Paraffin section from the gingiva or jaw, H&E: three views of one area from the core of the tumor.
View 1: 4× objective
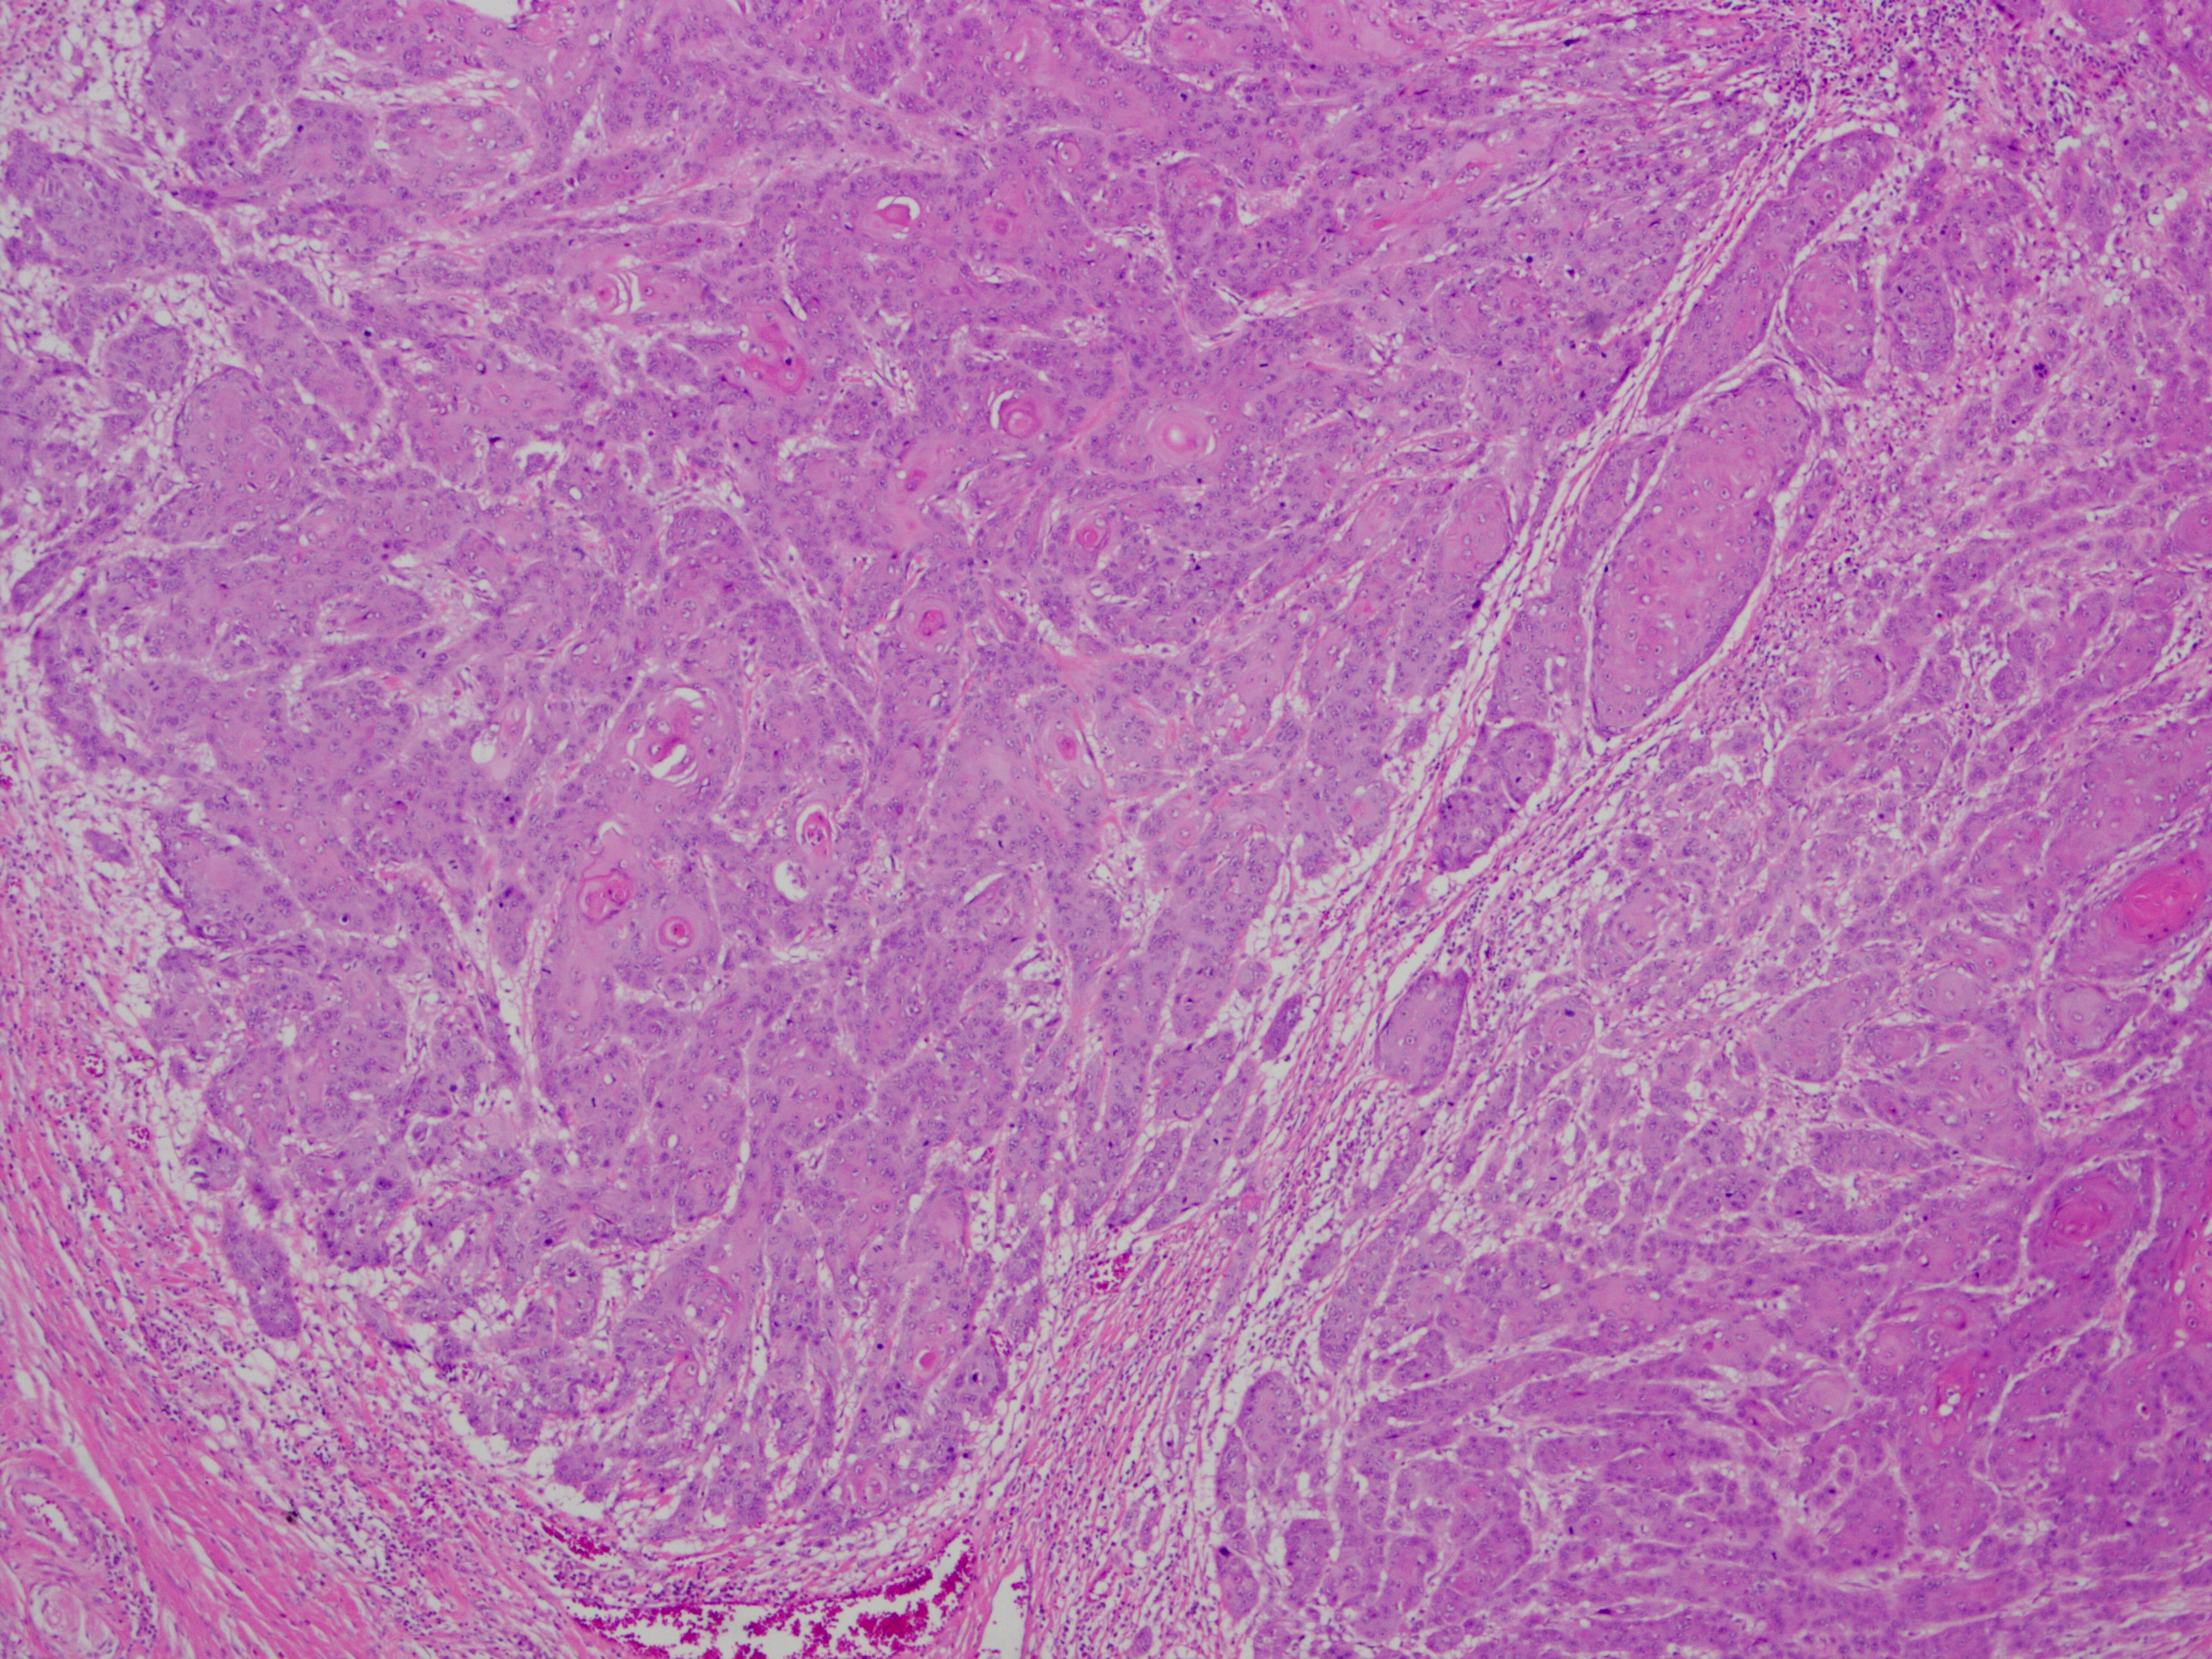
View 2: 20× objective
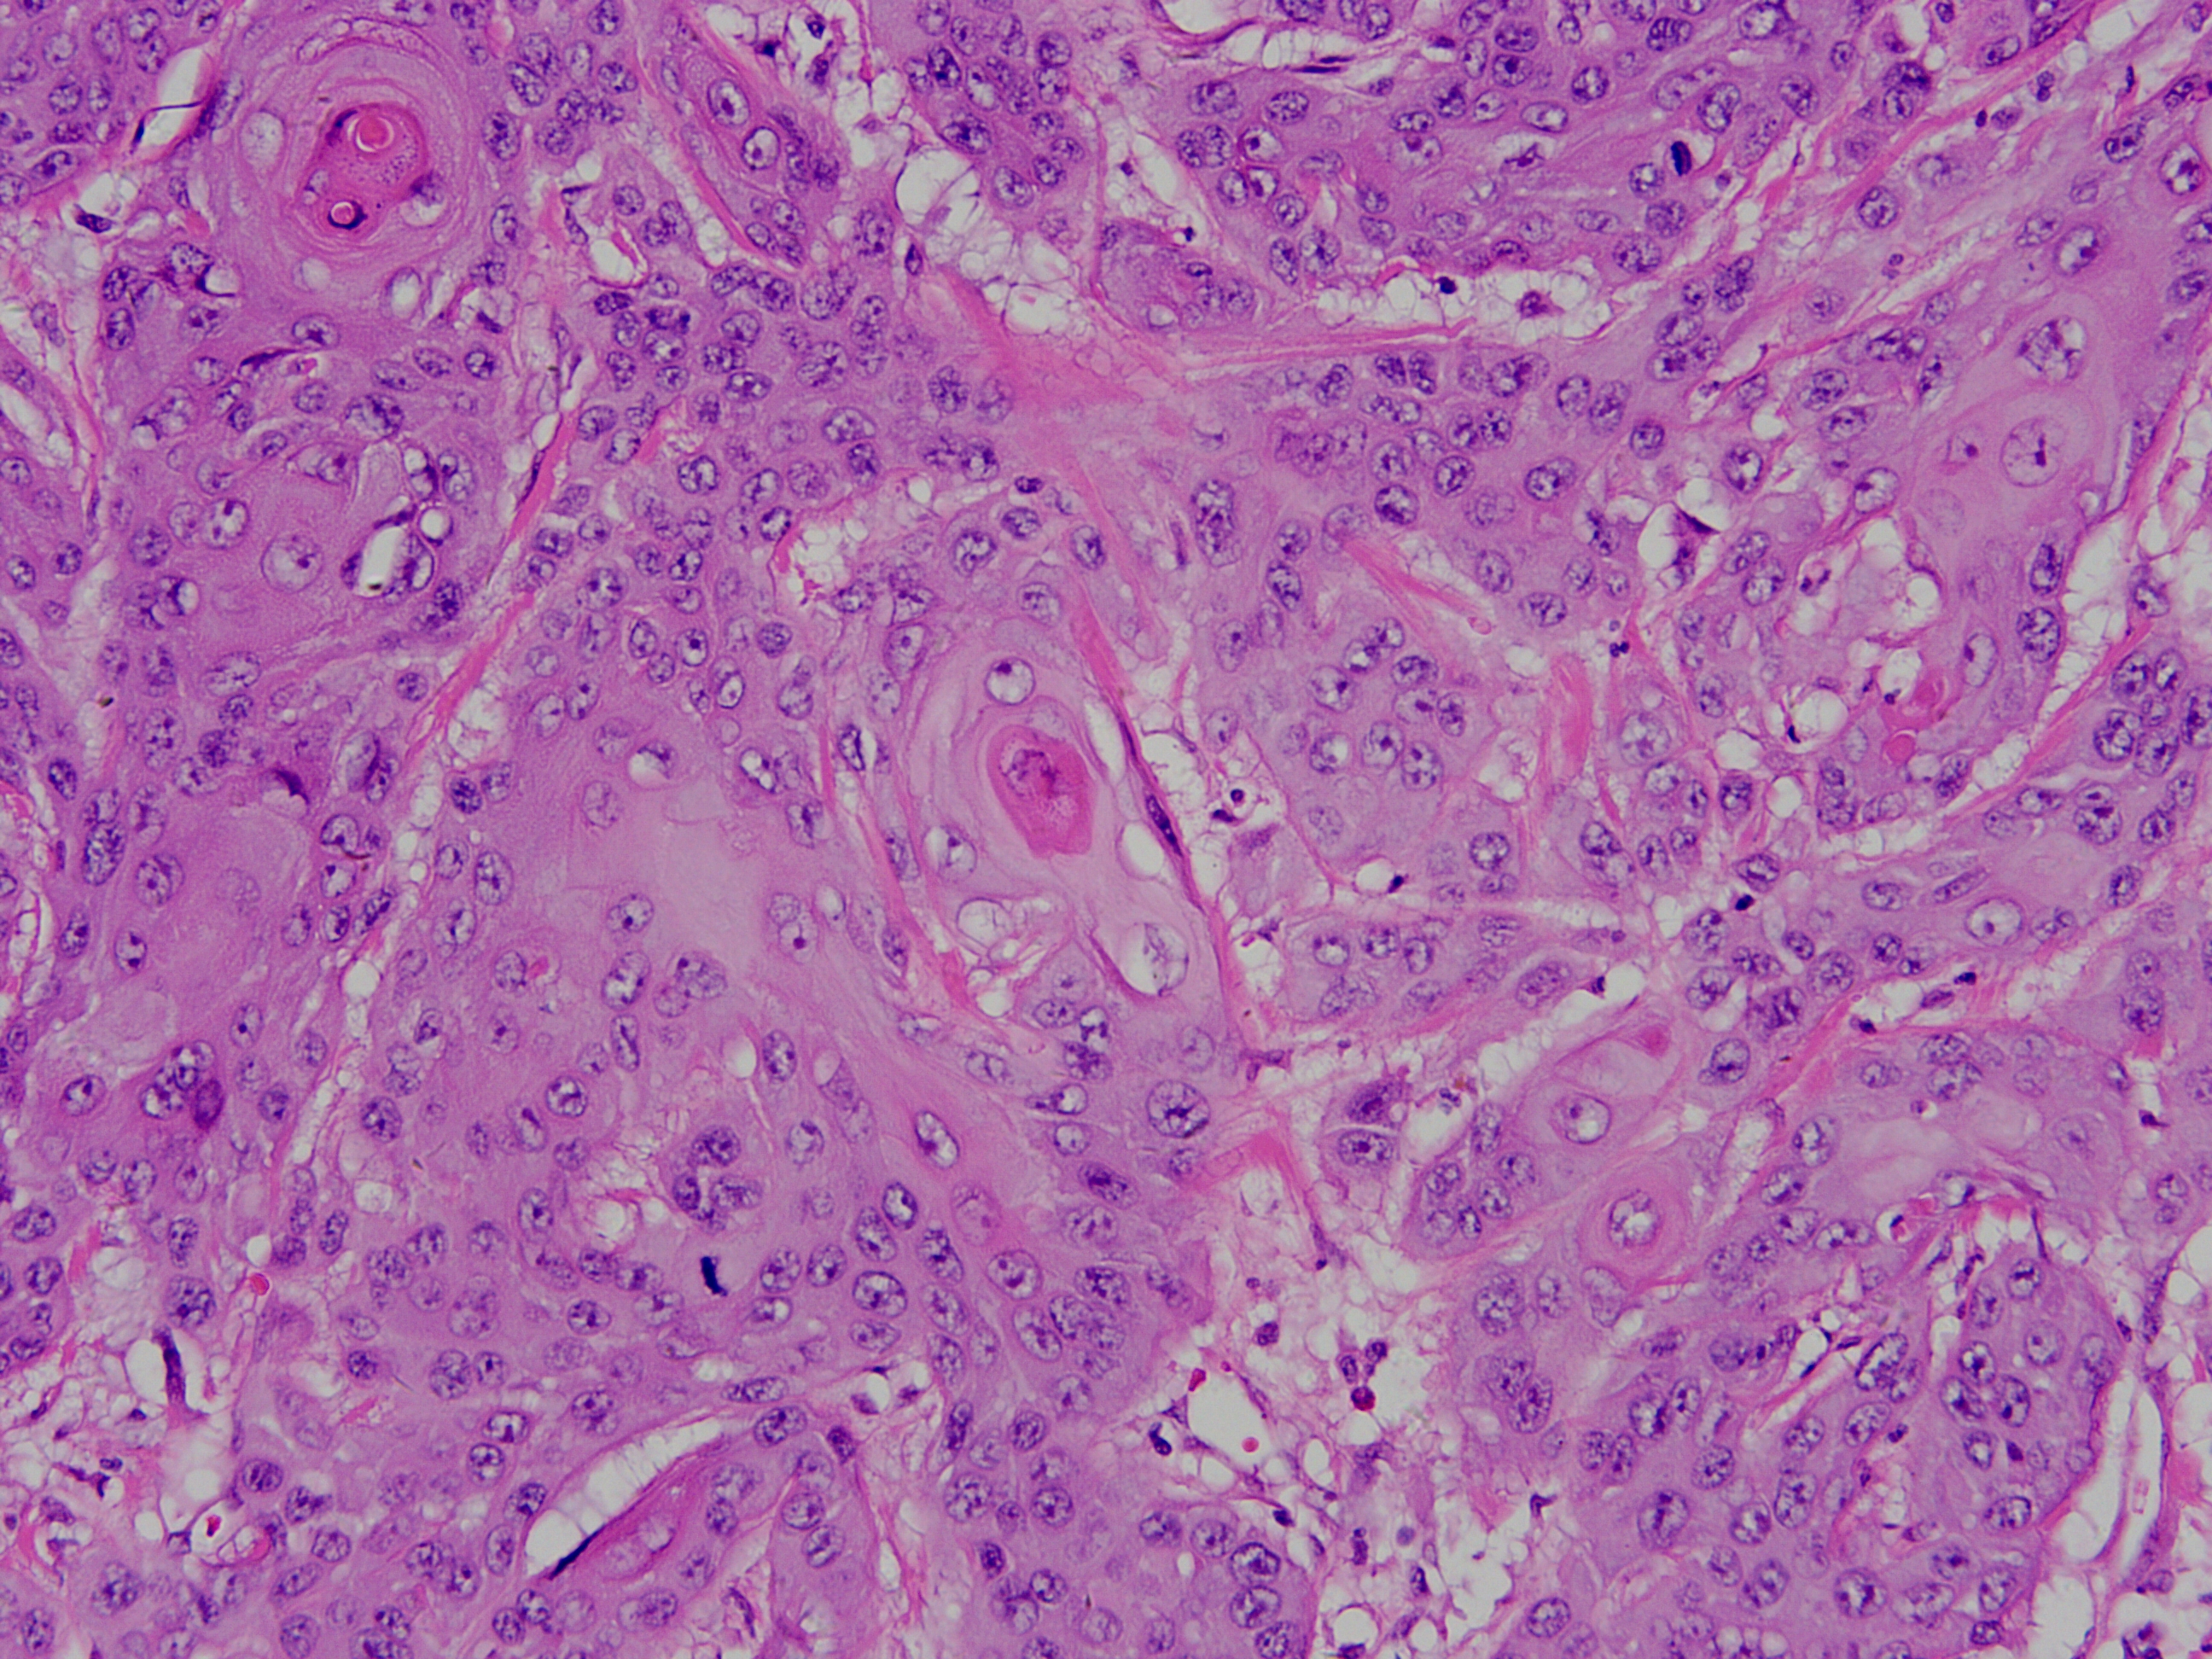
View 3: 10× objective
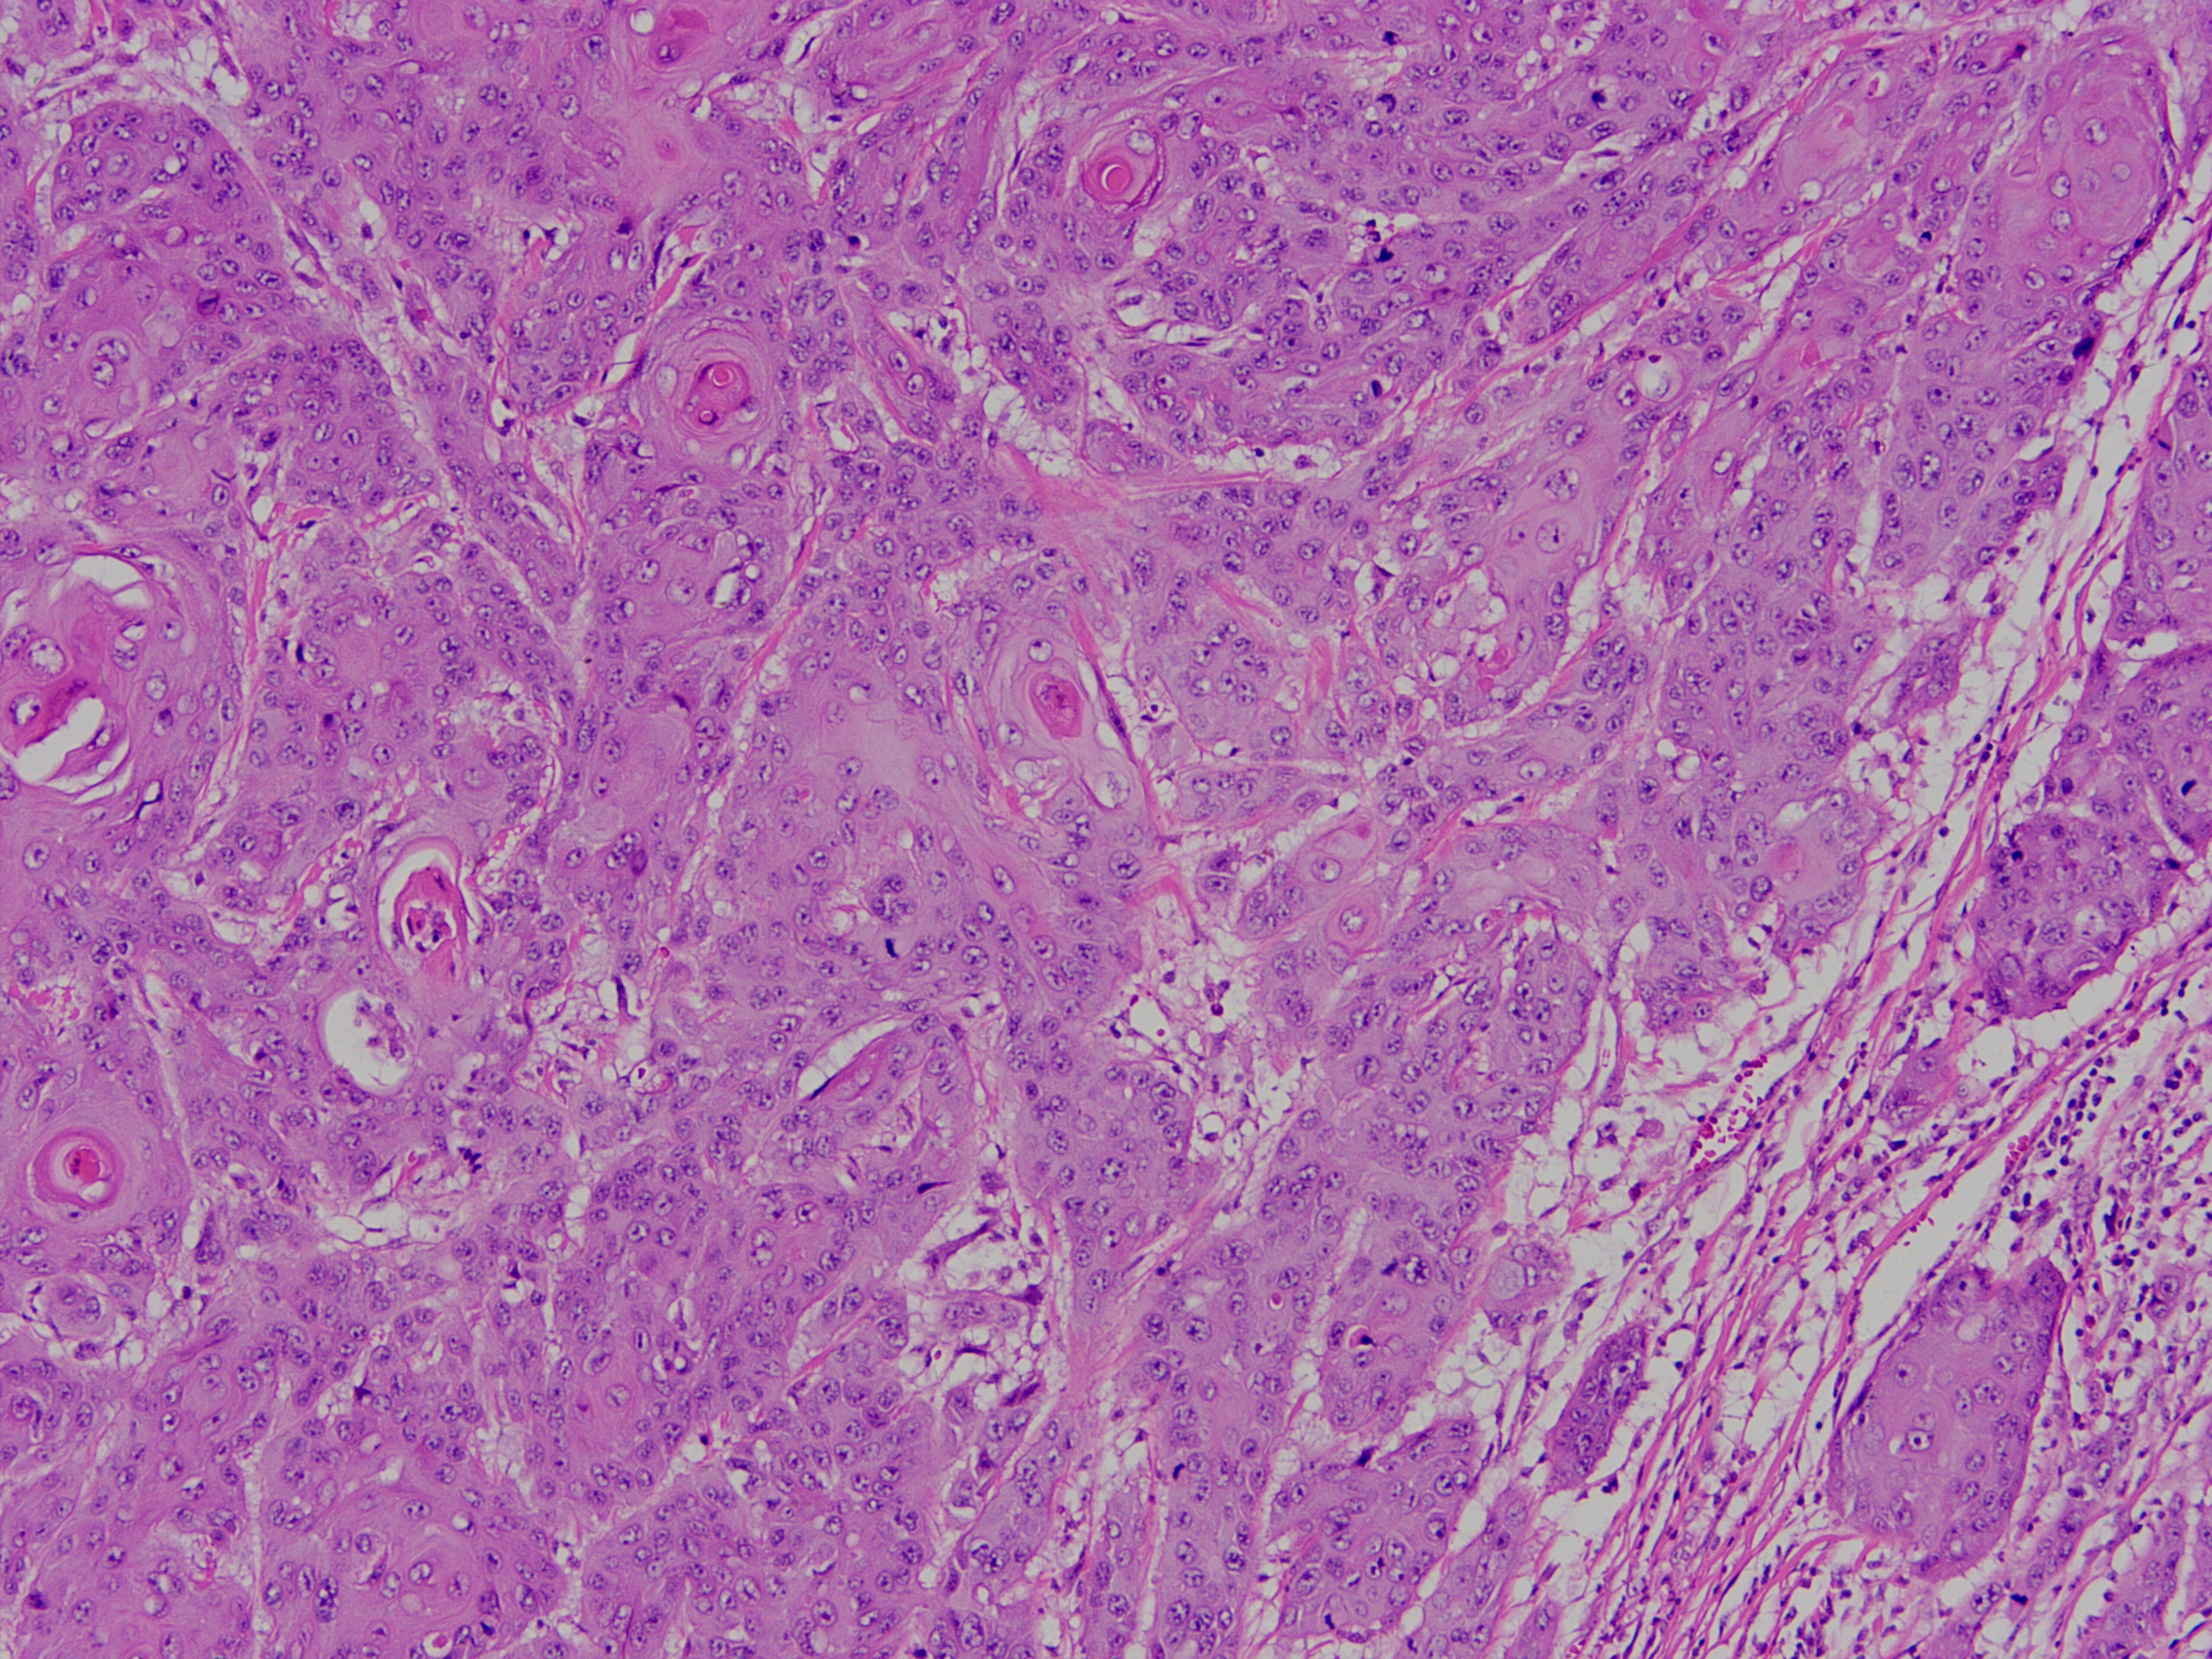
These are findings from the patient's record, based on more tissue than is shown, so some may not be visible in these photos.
Diagnosis: squamous cell carcinoma
Differentiation: moderately differentiated
Intravascular tumor emboli: not recorded
Perineural invasion (PNI): not recorded
Resection margin: clear of tumor